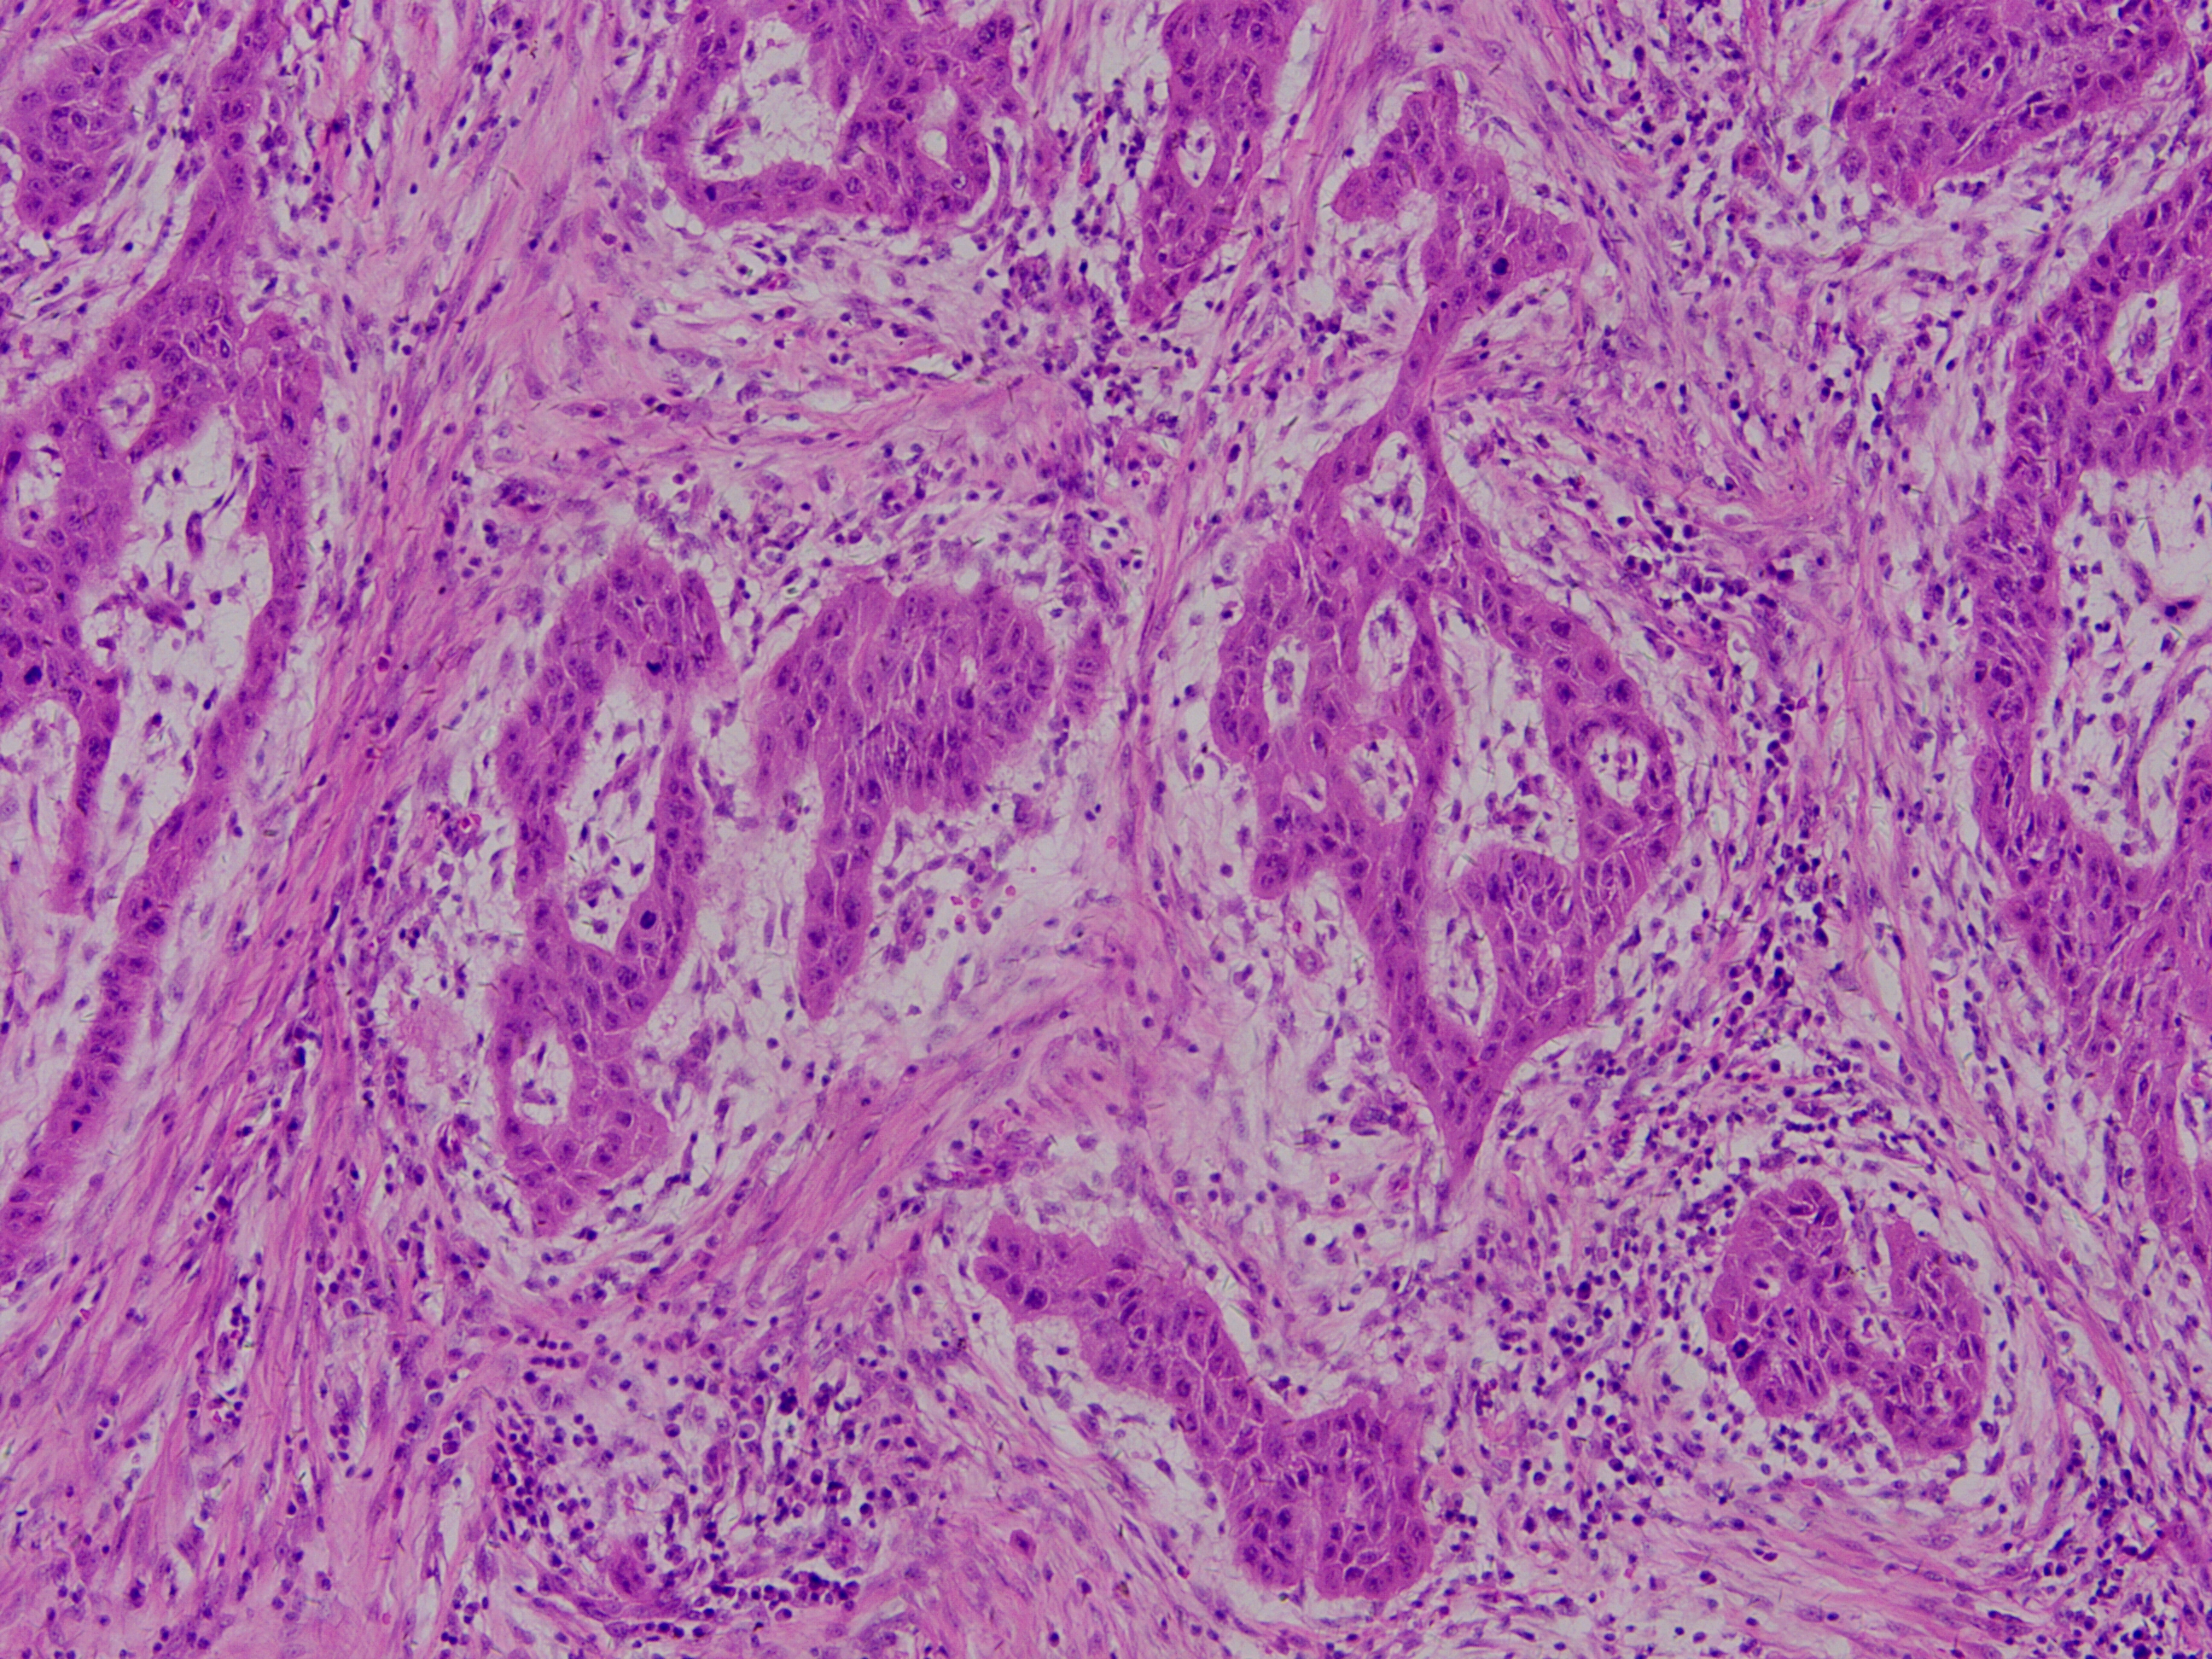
Figure 1. H&E, original magnification ×100.
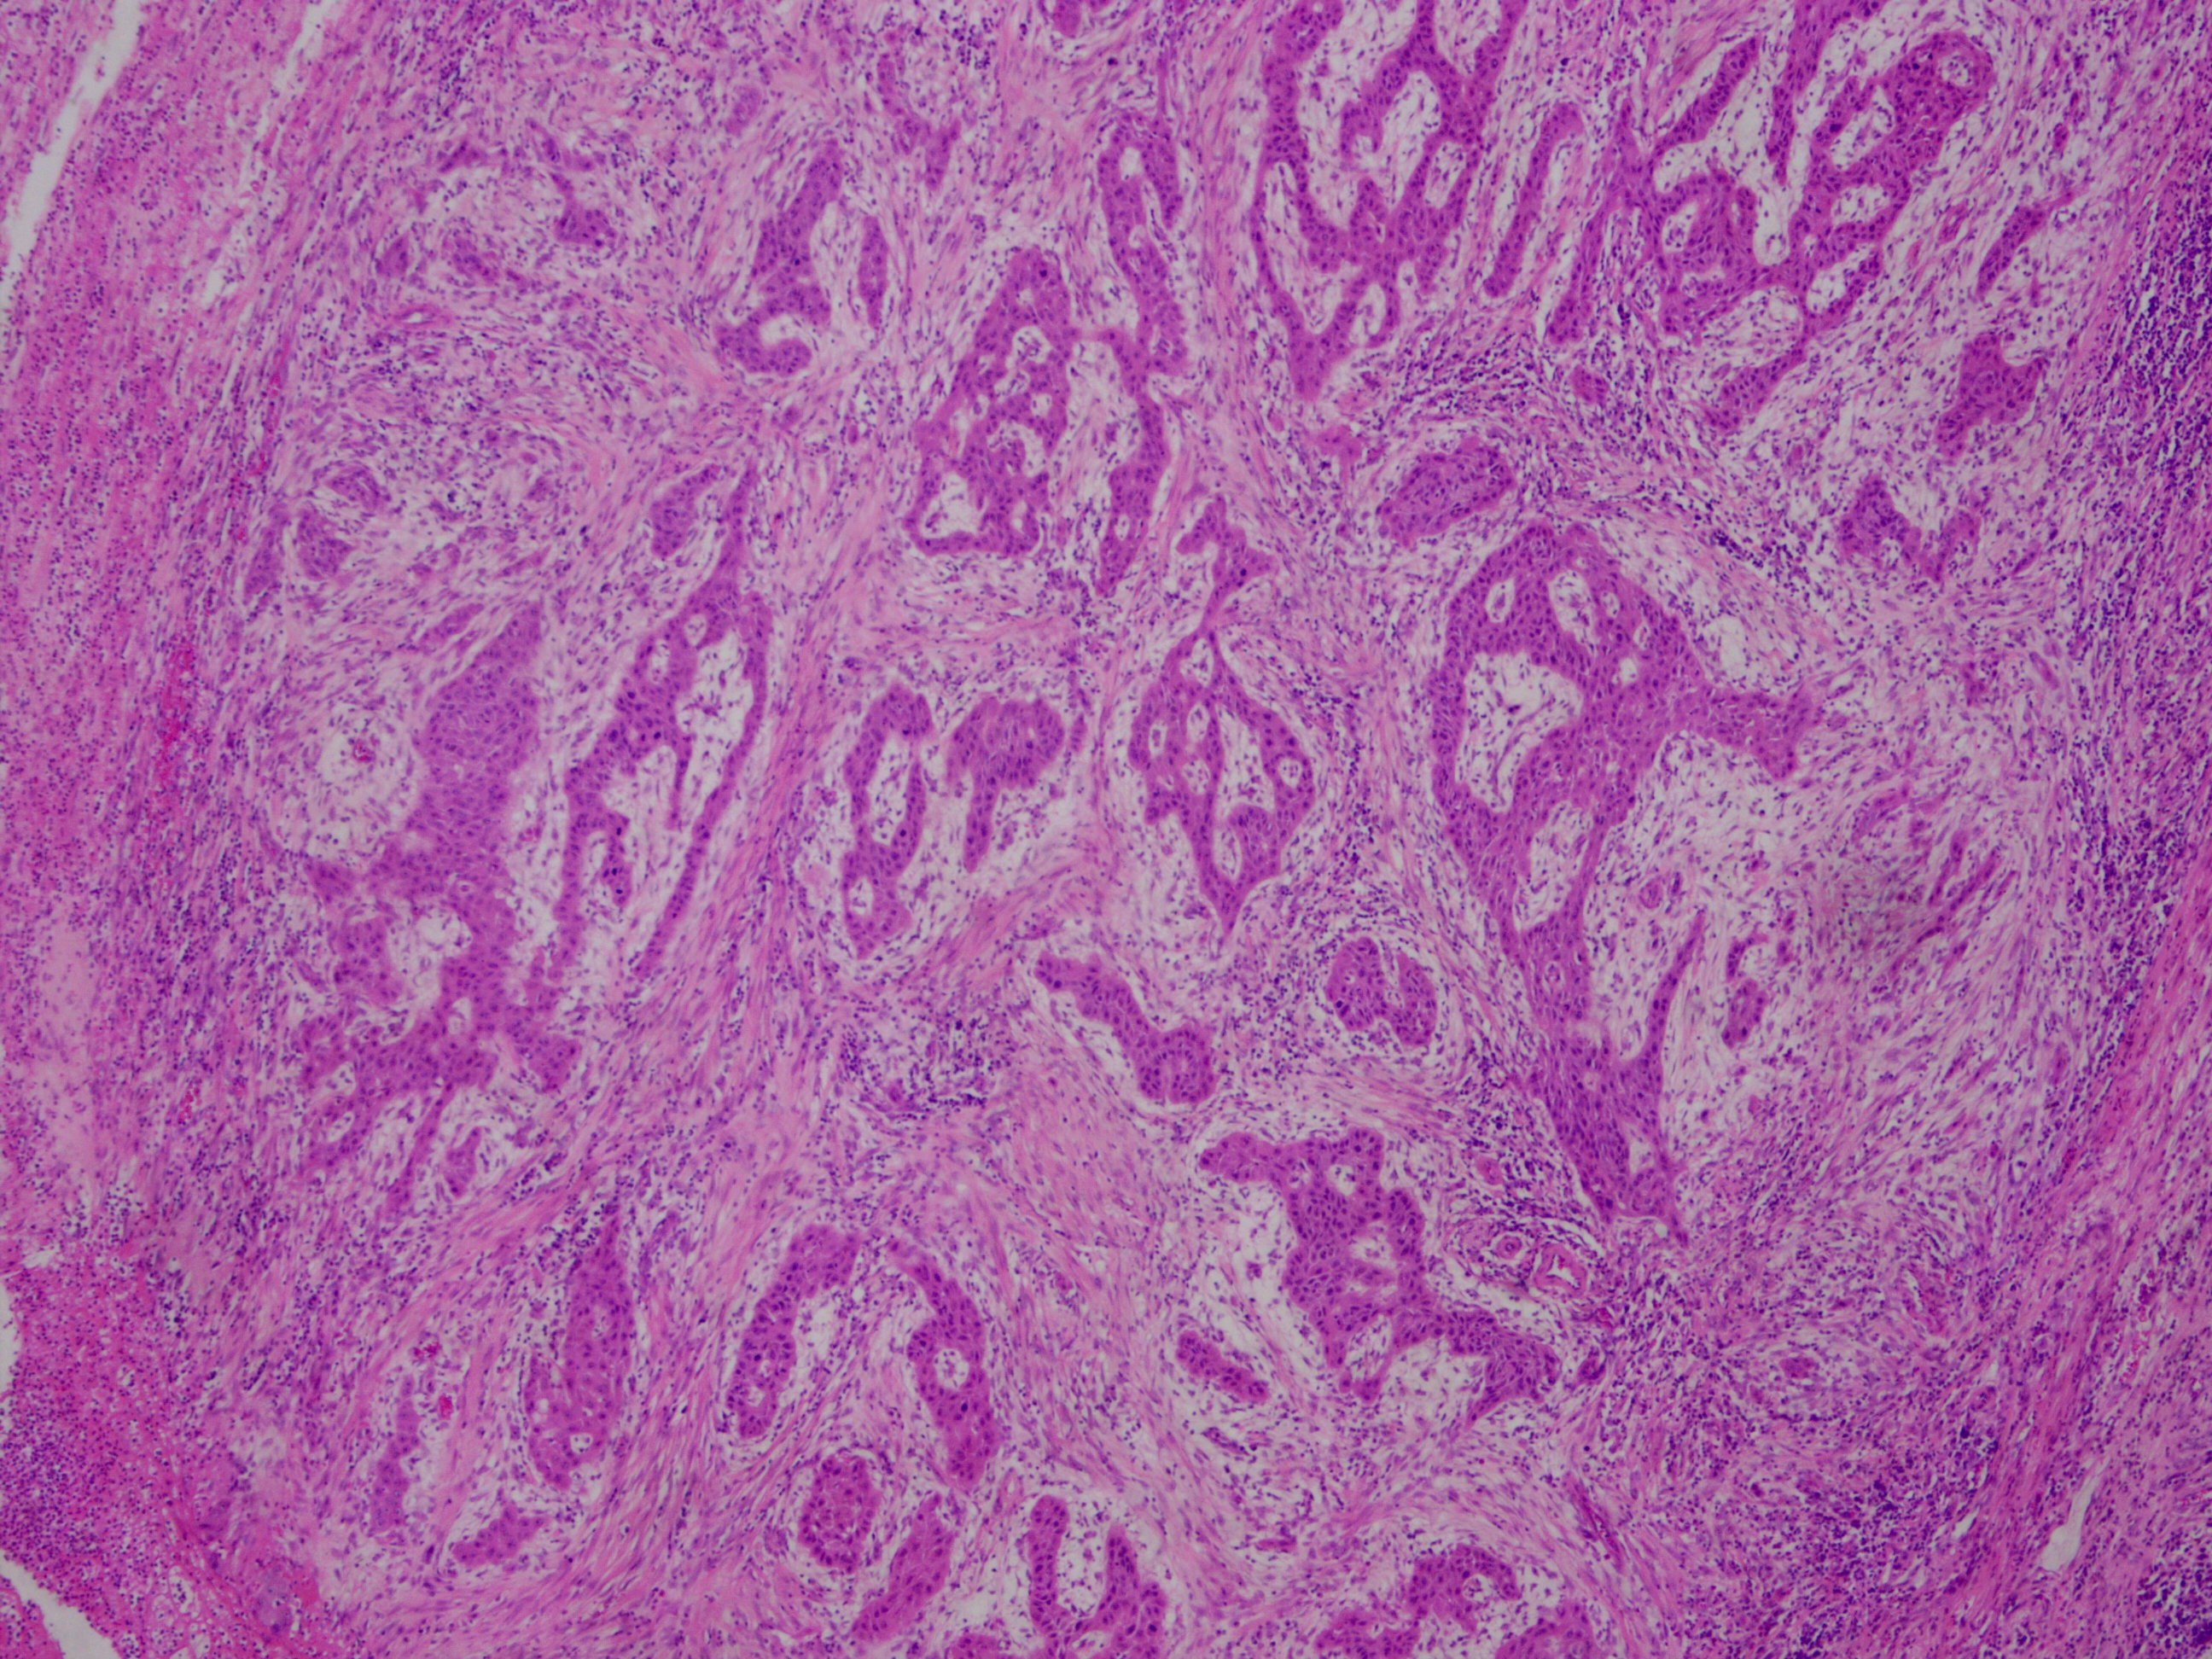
Figure 2. H&E, original magnification ×40.
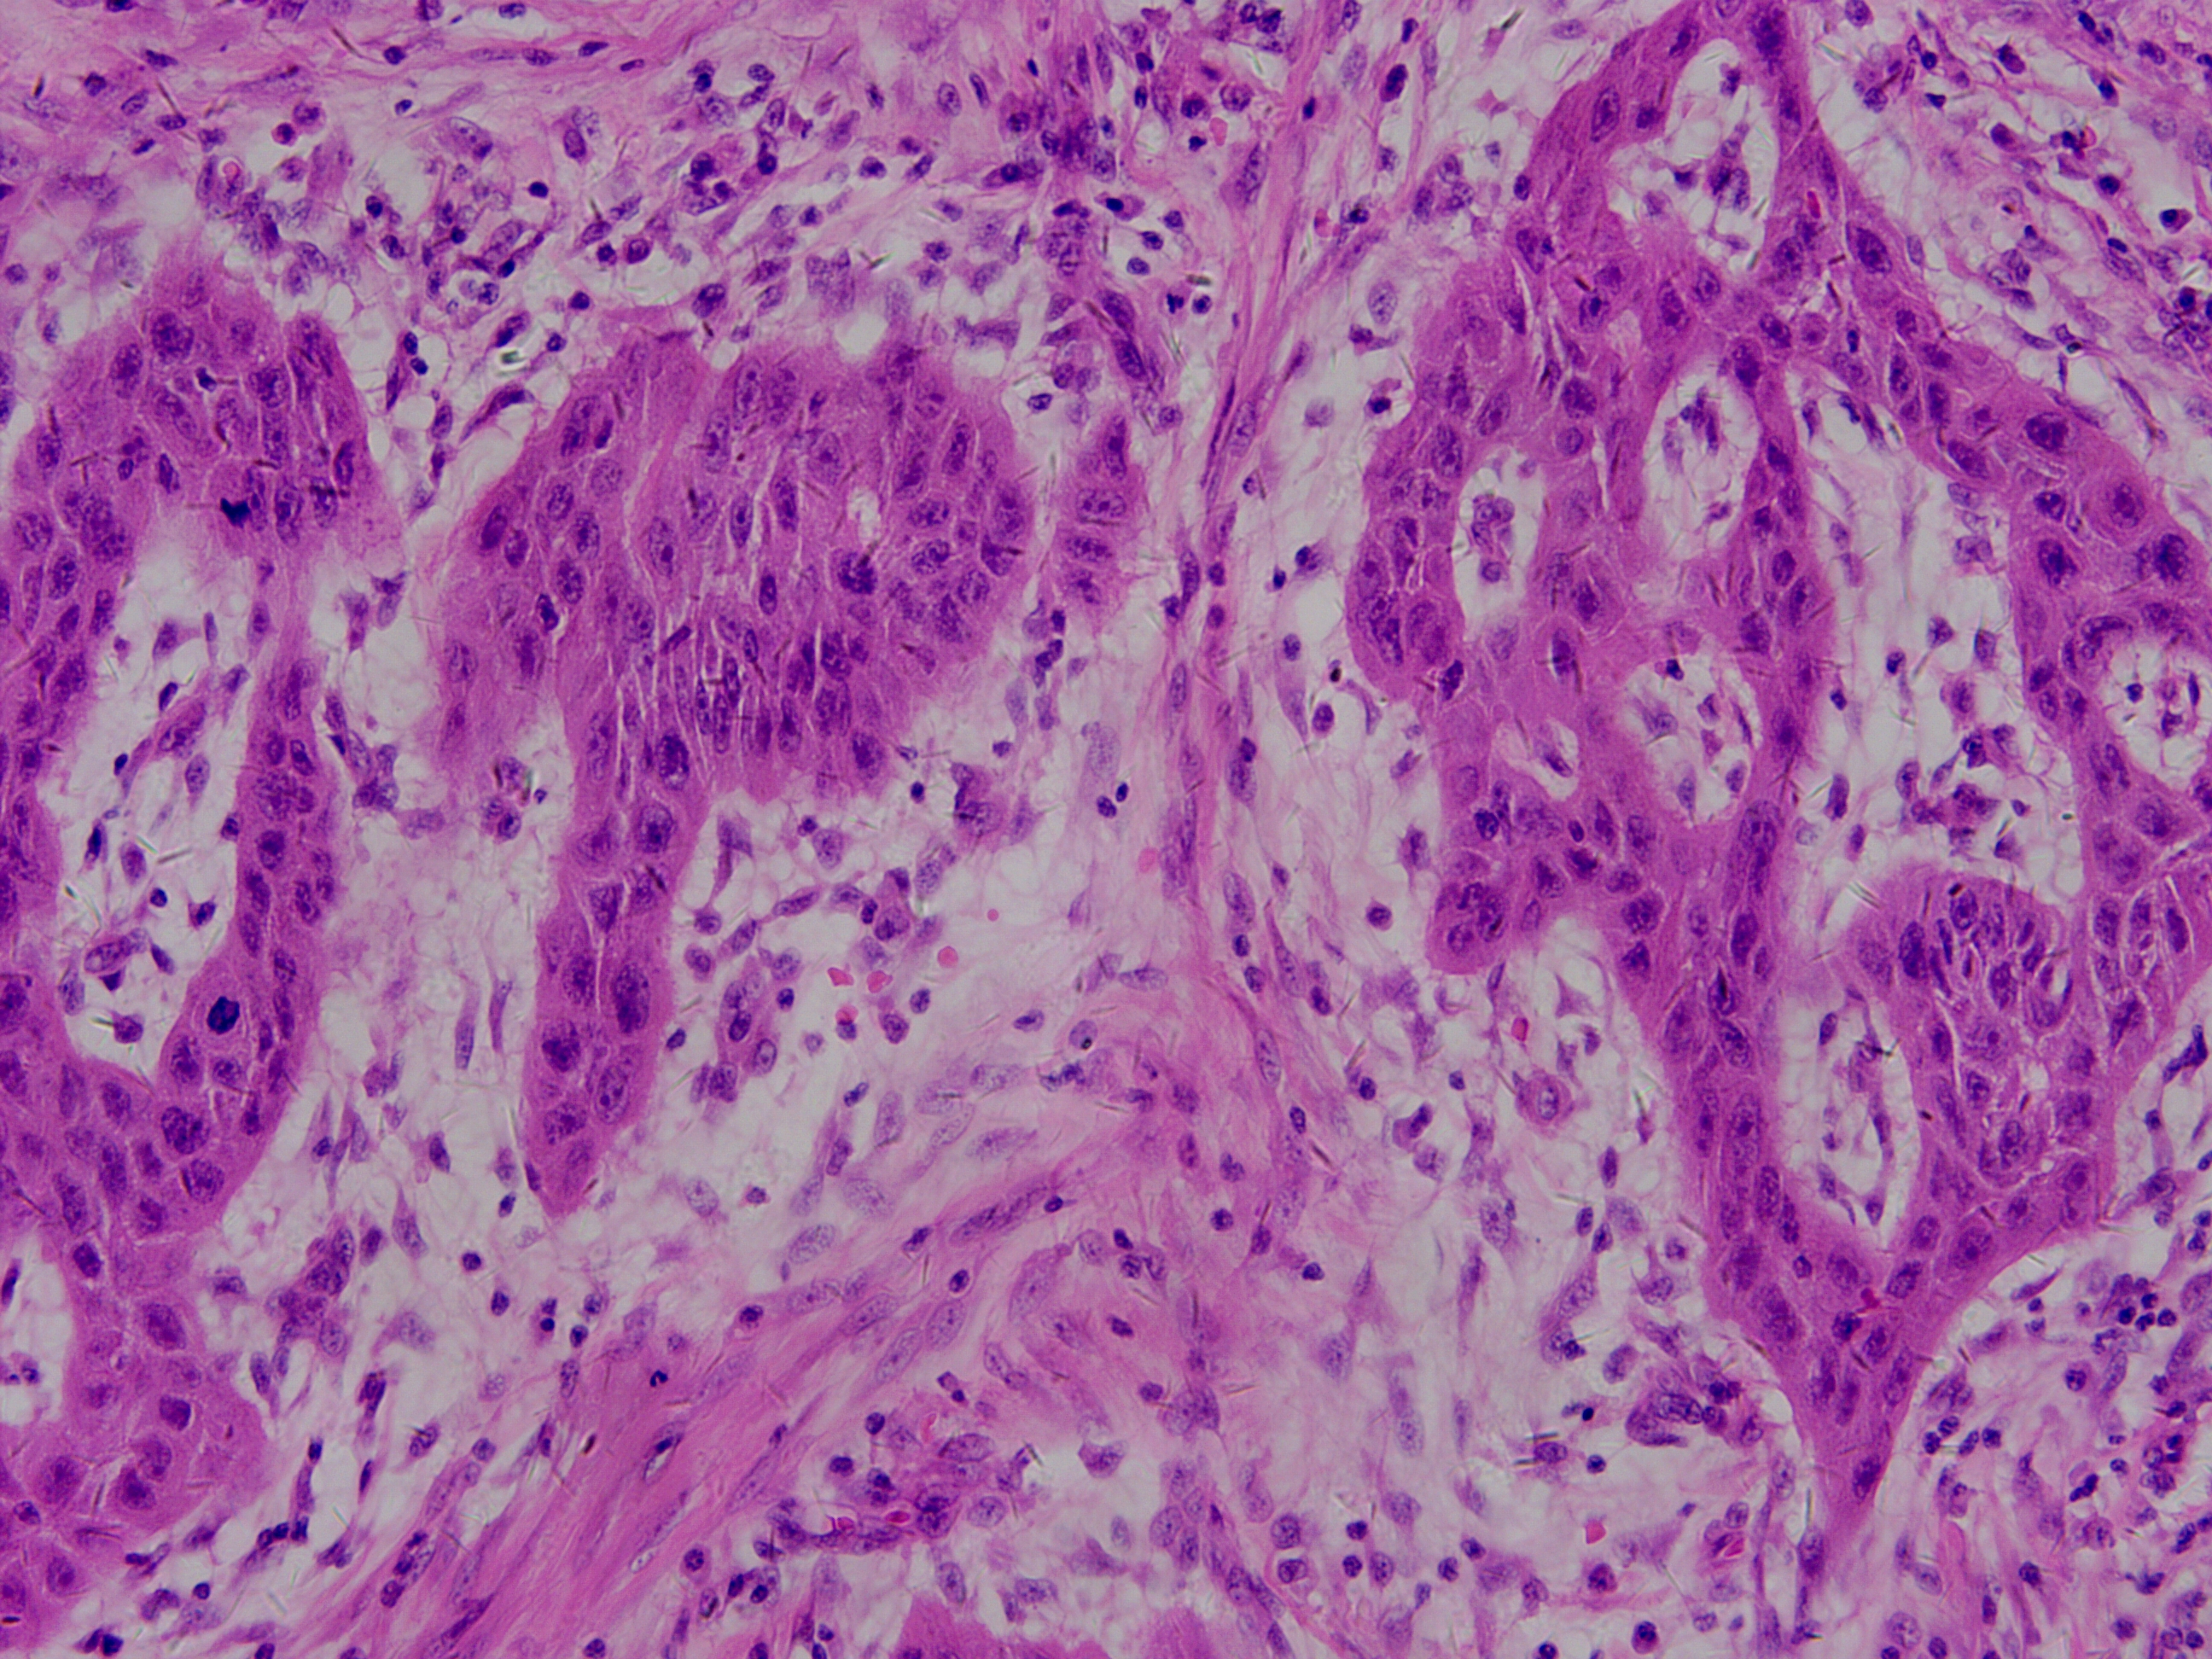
Figure 3. H&E, original magnification ×200.
Three microscope photos: a lesion removed from the gingiva or jaw, stained with H&E, showing the central part of the tumor.
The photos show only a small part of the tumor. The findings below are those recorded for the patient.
The patient's tumor was reported as moderately differentiated oral squamous cell carcinoma. There is no record of perineural invasion, intravascular tumor emboli or regional lymph node metastasis. The resection margin was recorded as clear of tumor.